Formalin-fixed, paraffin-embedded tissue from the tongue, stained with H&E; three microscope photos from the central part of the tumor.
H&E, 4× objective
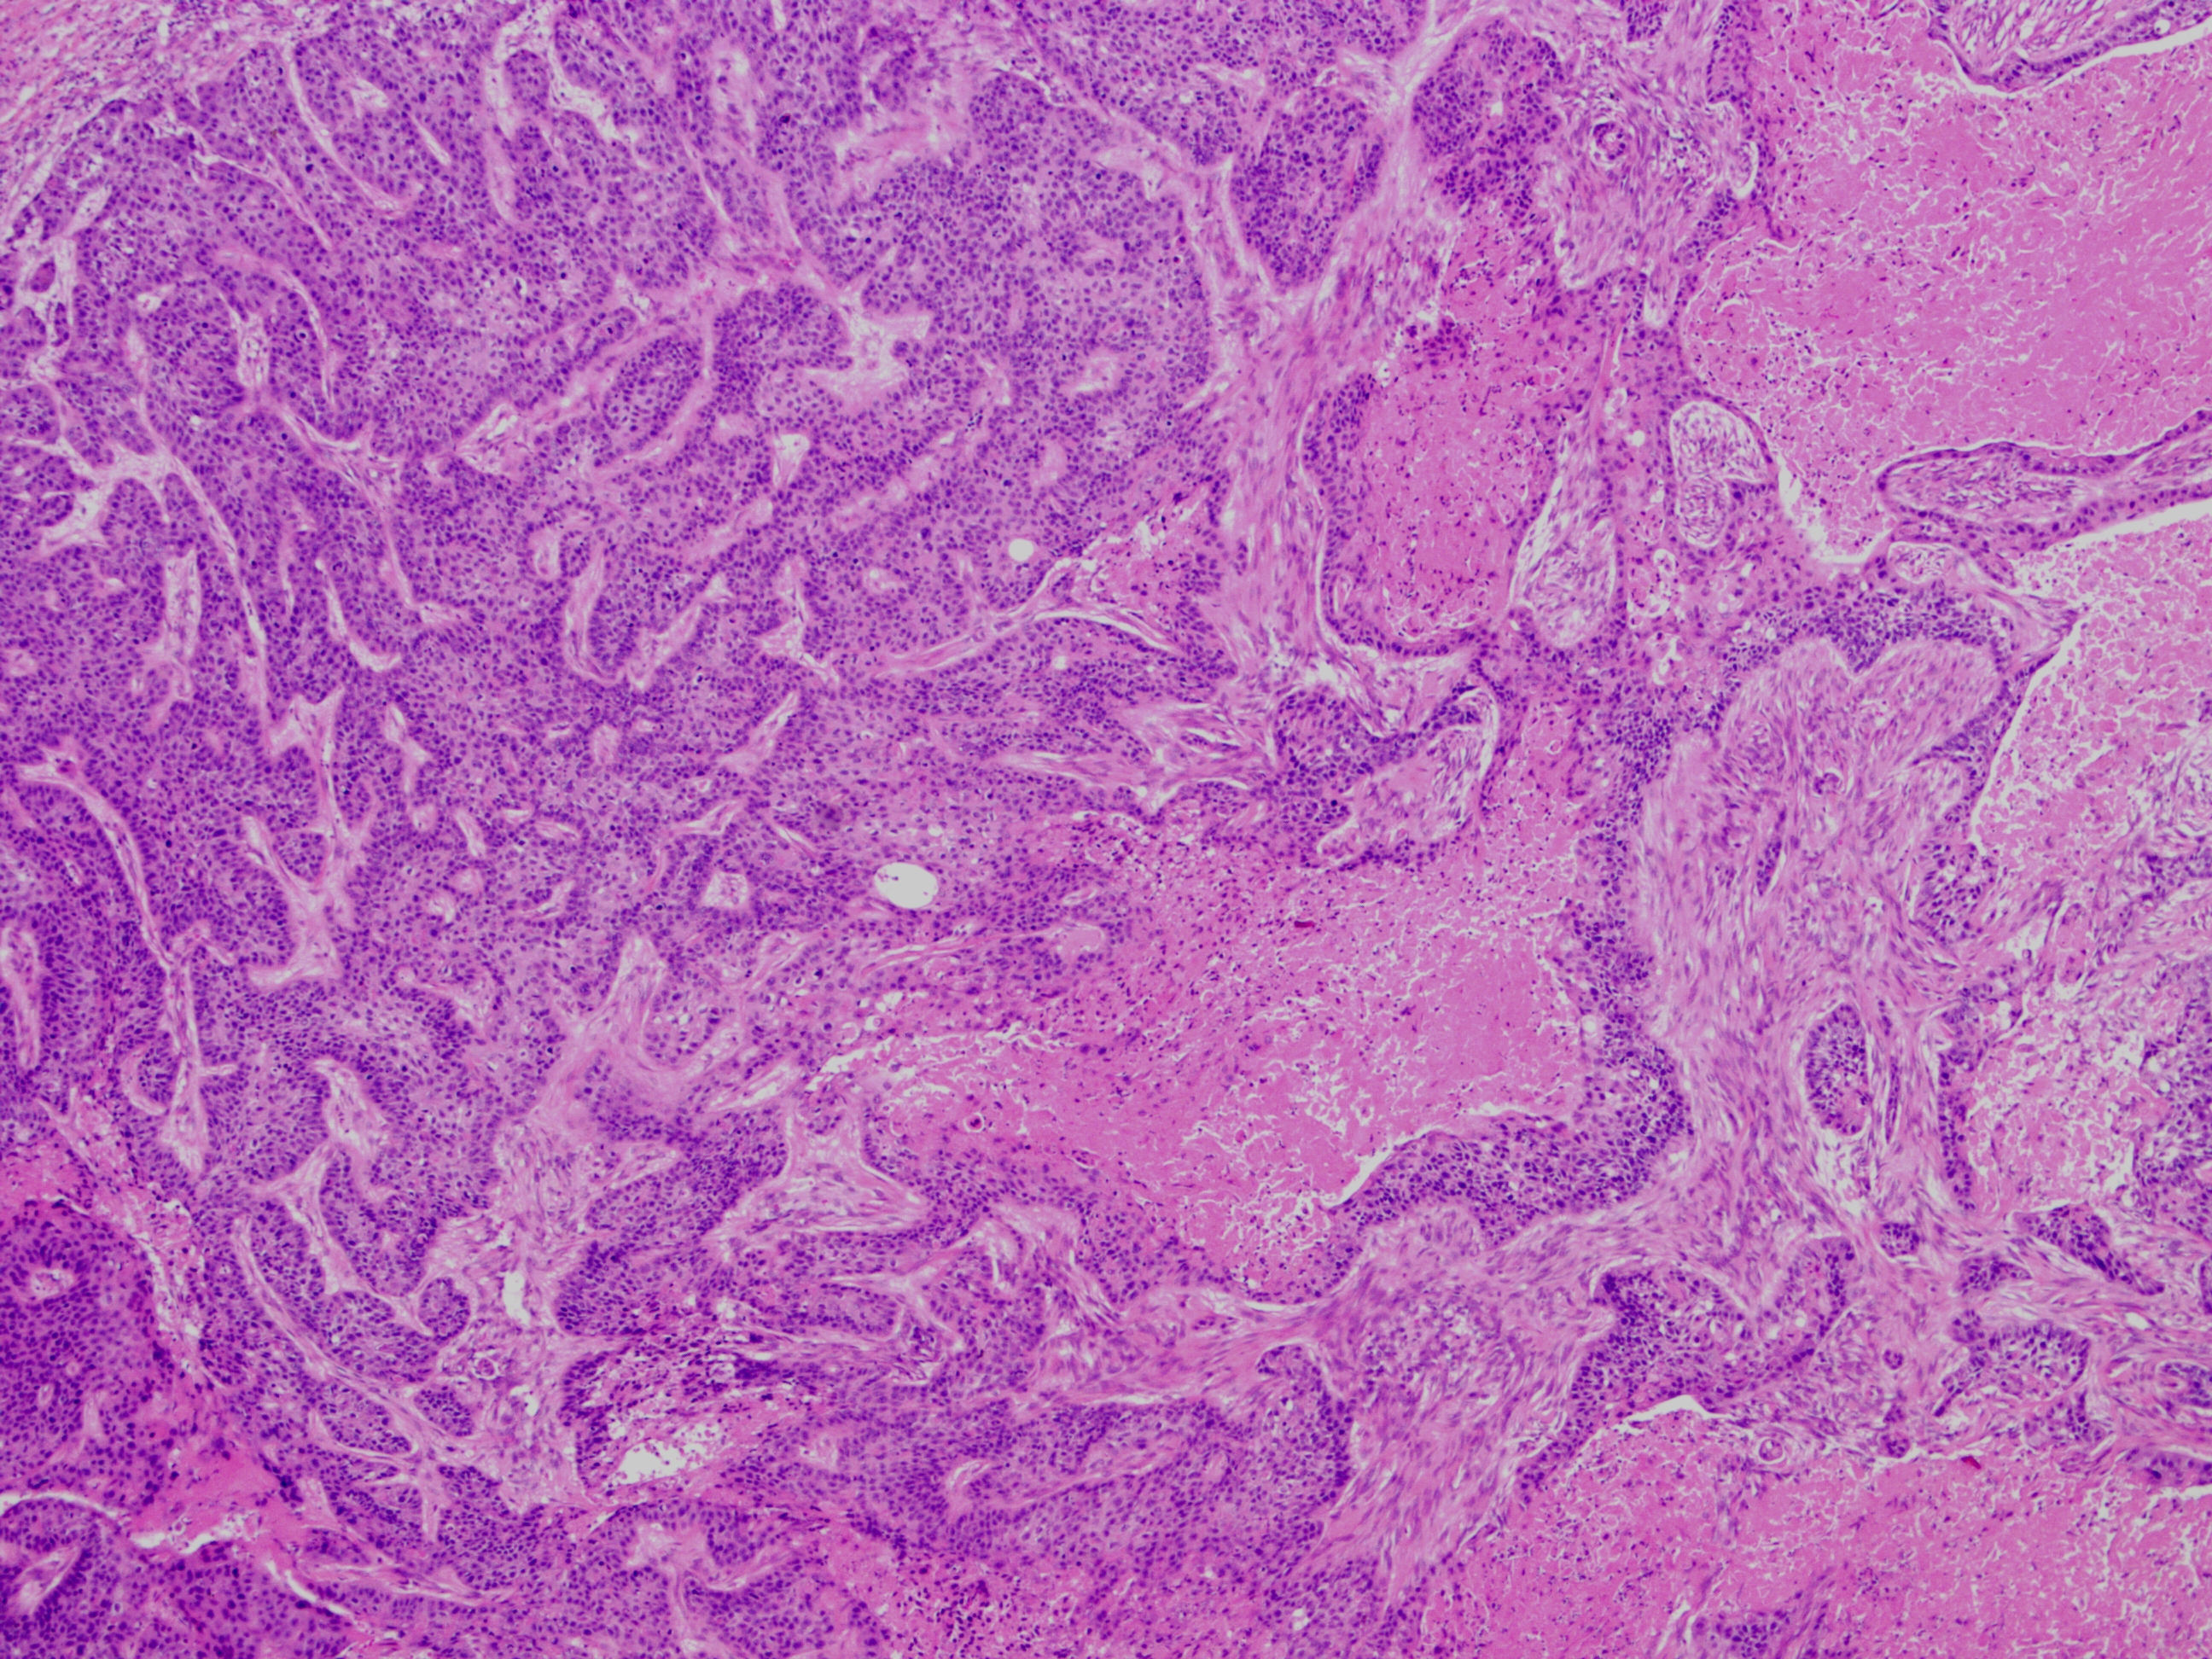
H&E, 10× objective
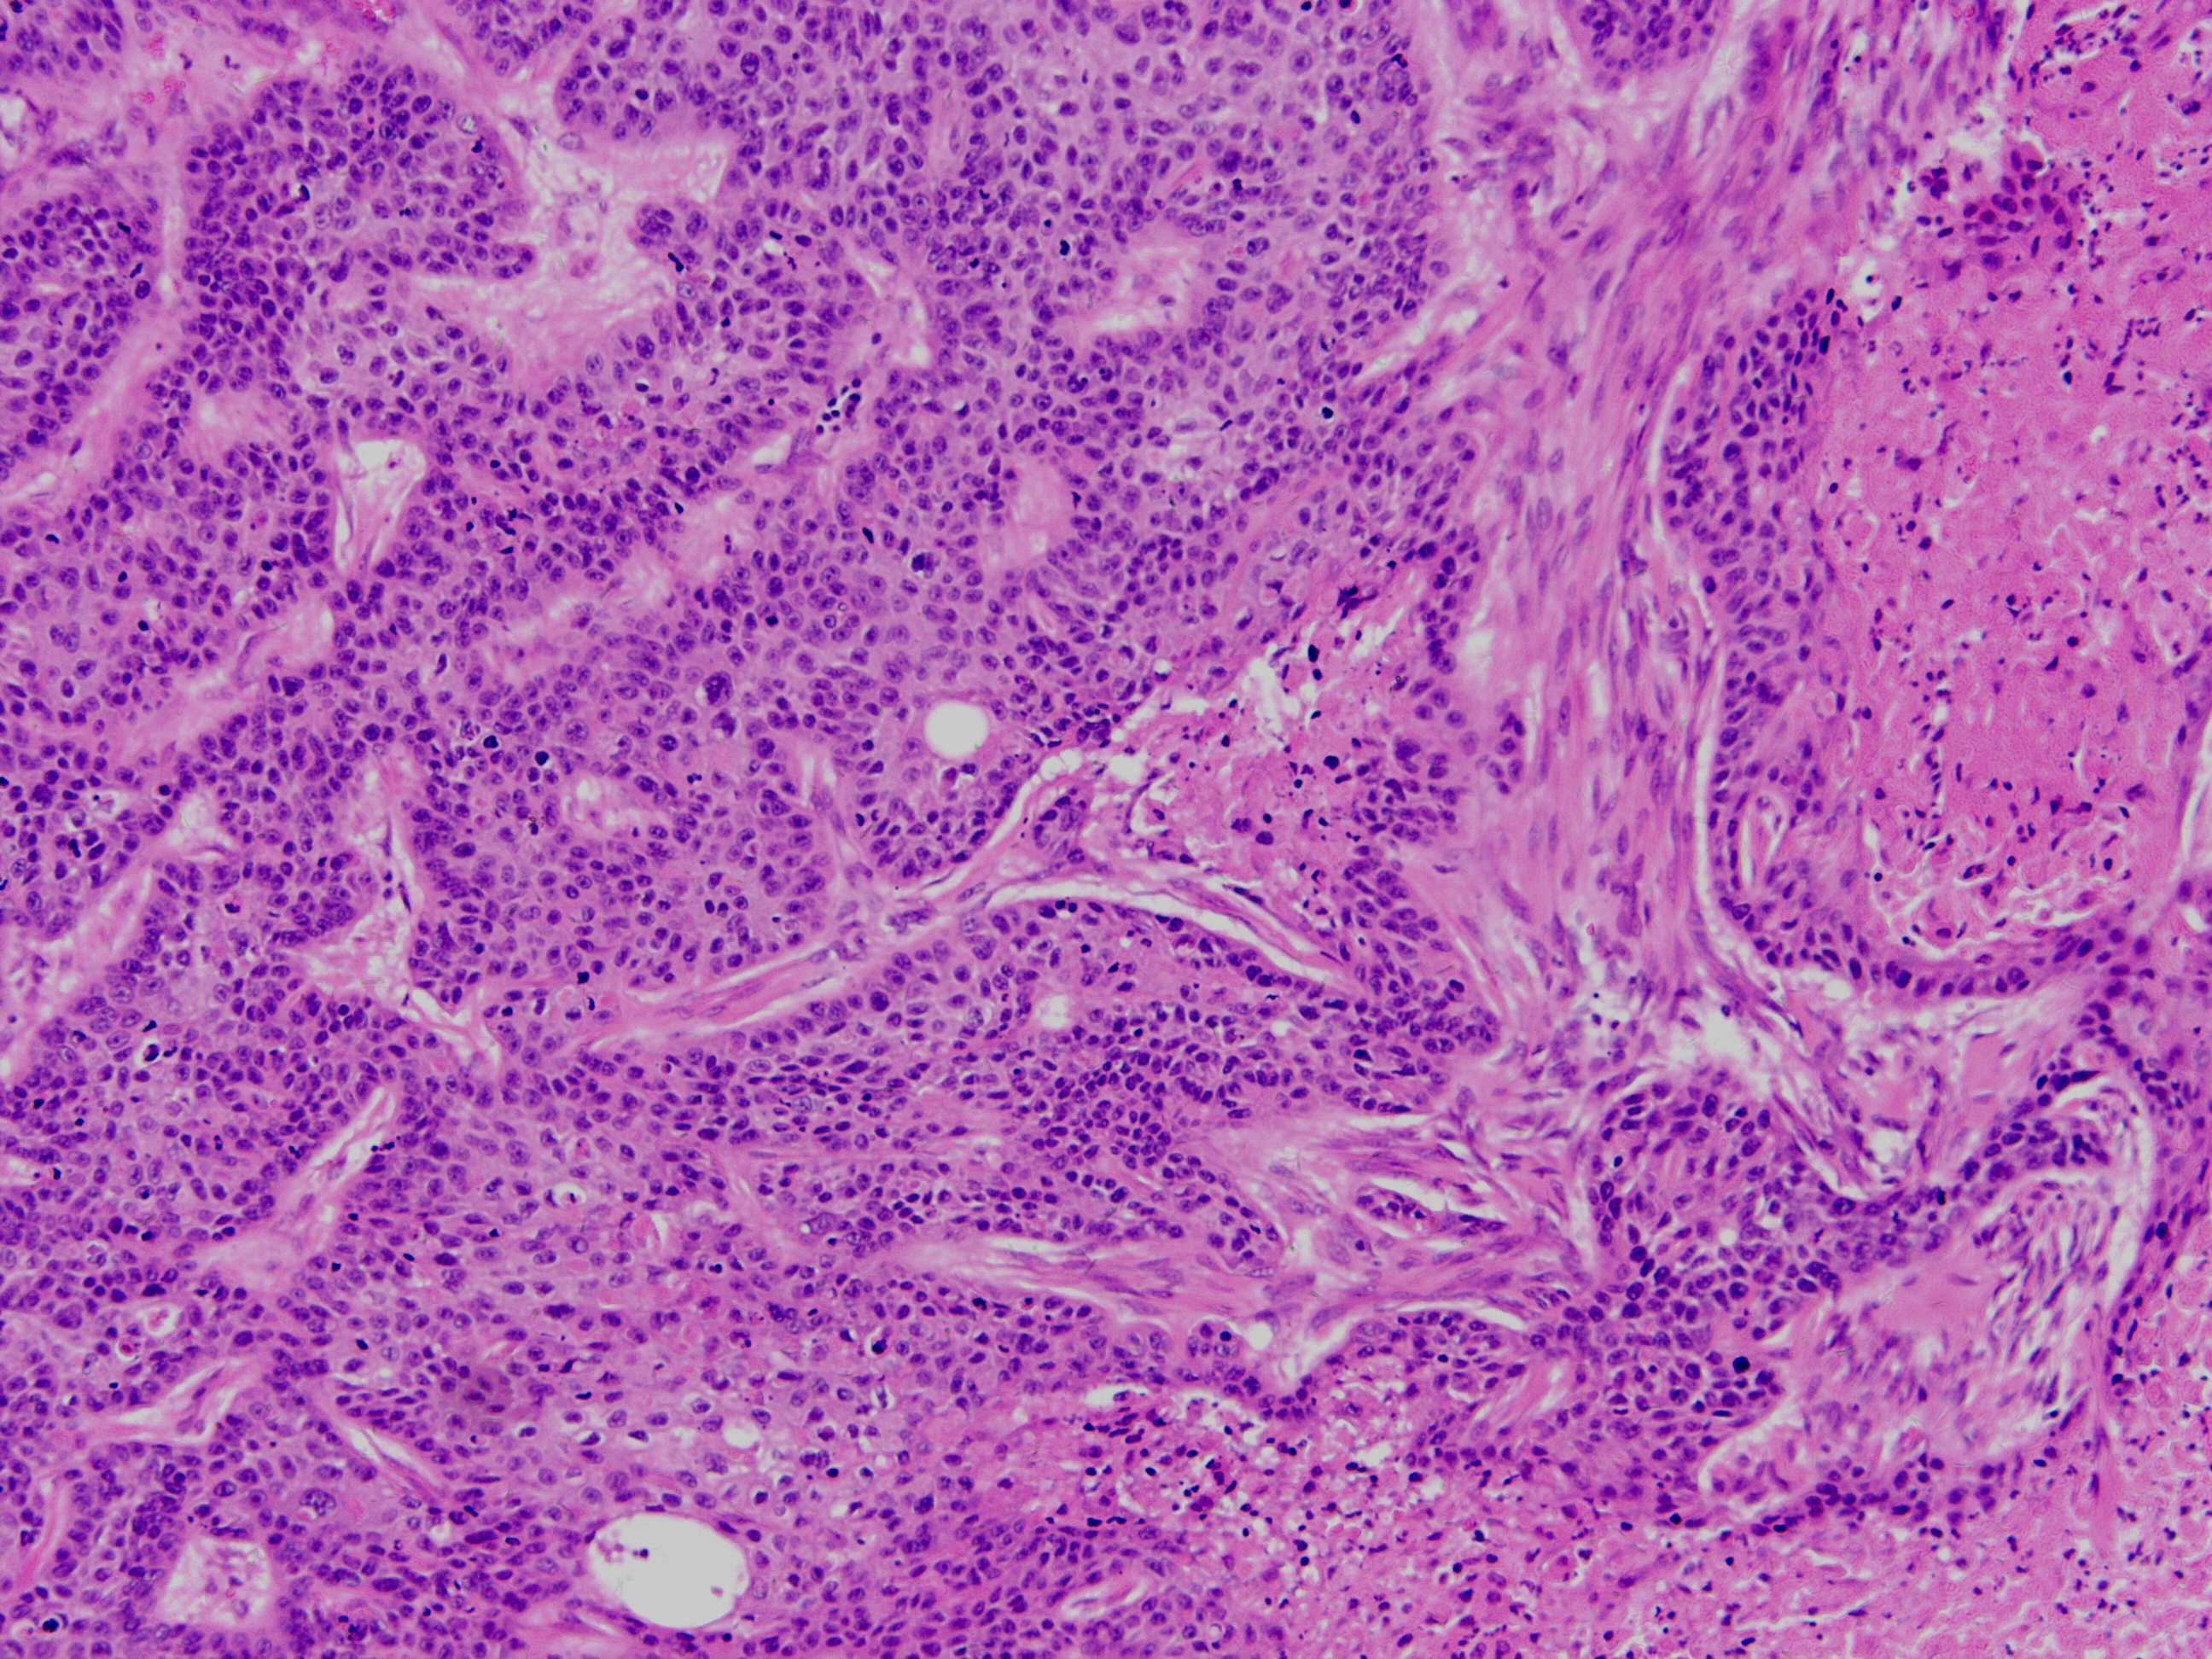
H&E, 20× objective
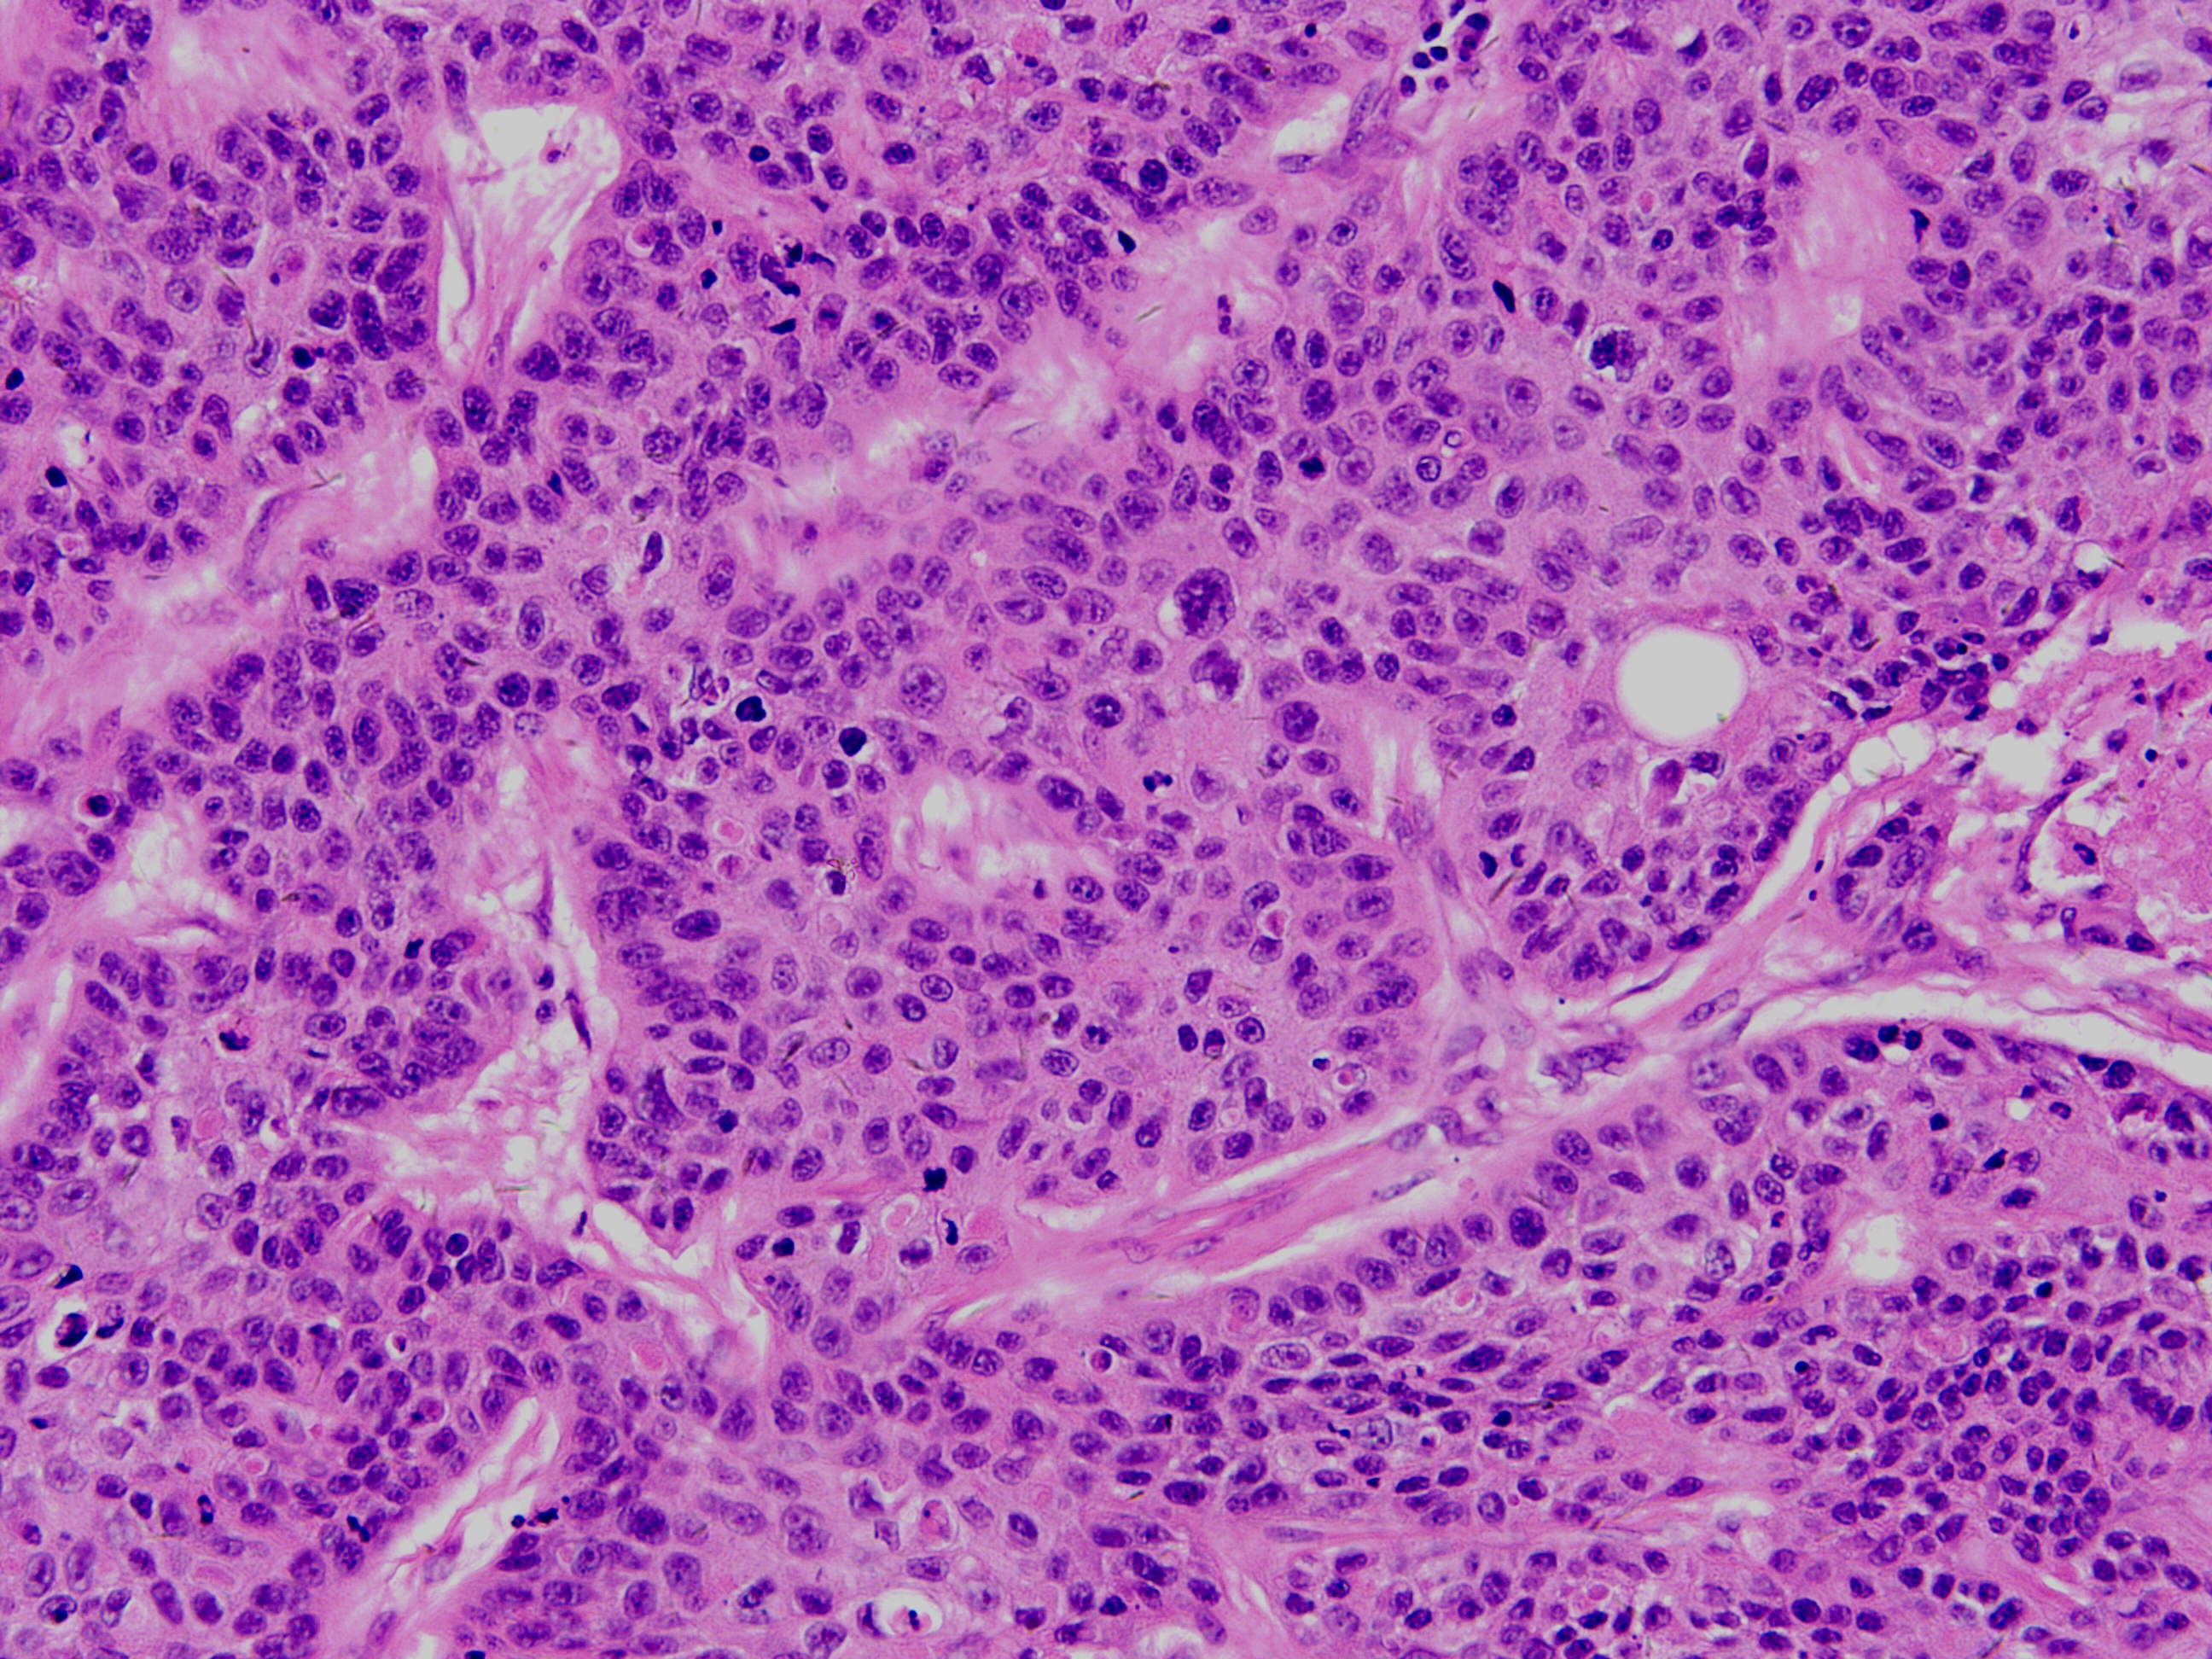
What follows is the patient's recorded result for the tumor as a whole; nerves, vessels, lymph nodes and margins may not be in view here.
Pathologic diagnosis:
Moderately differentiated squamous cell carcinoma of the tongue.
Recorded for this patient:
There is no record of perineural invasion, intravascular tumor emboli or regional lymph node metastasis. The surgical margin was clear of tumor.